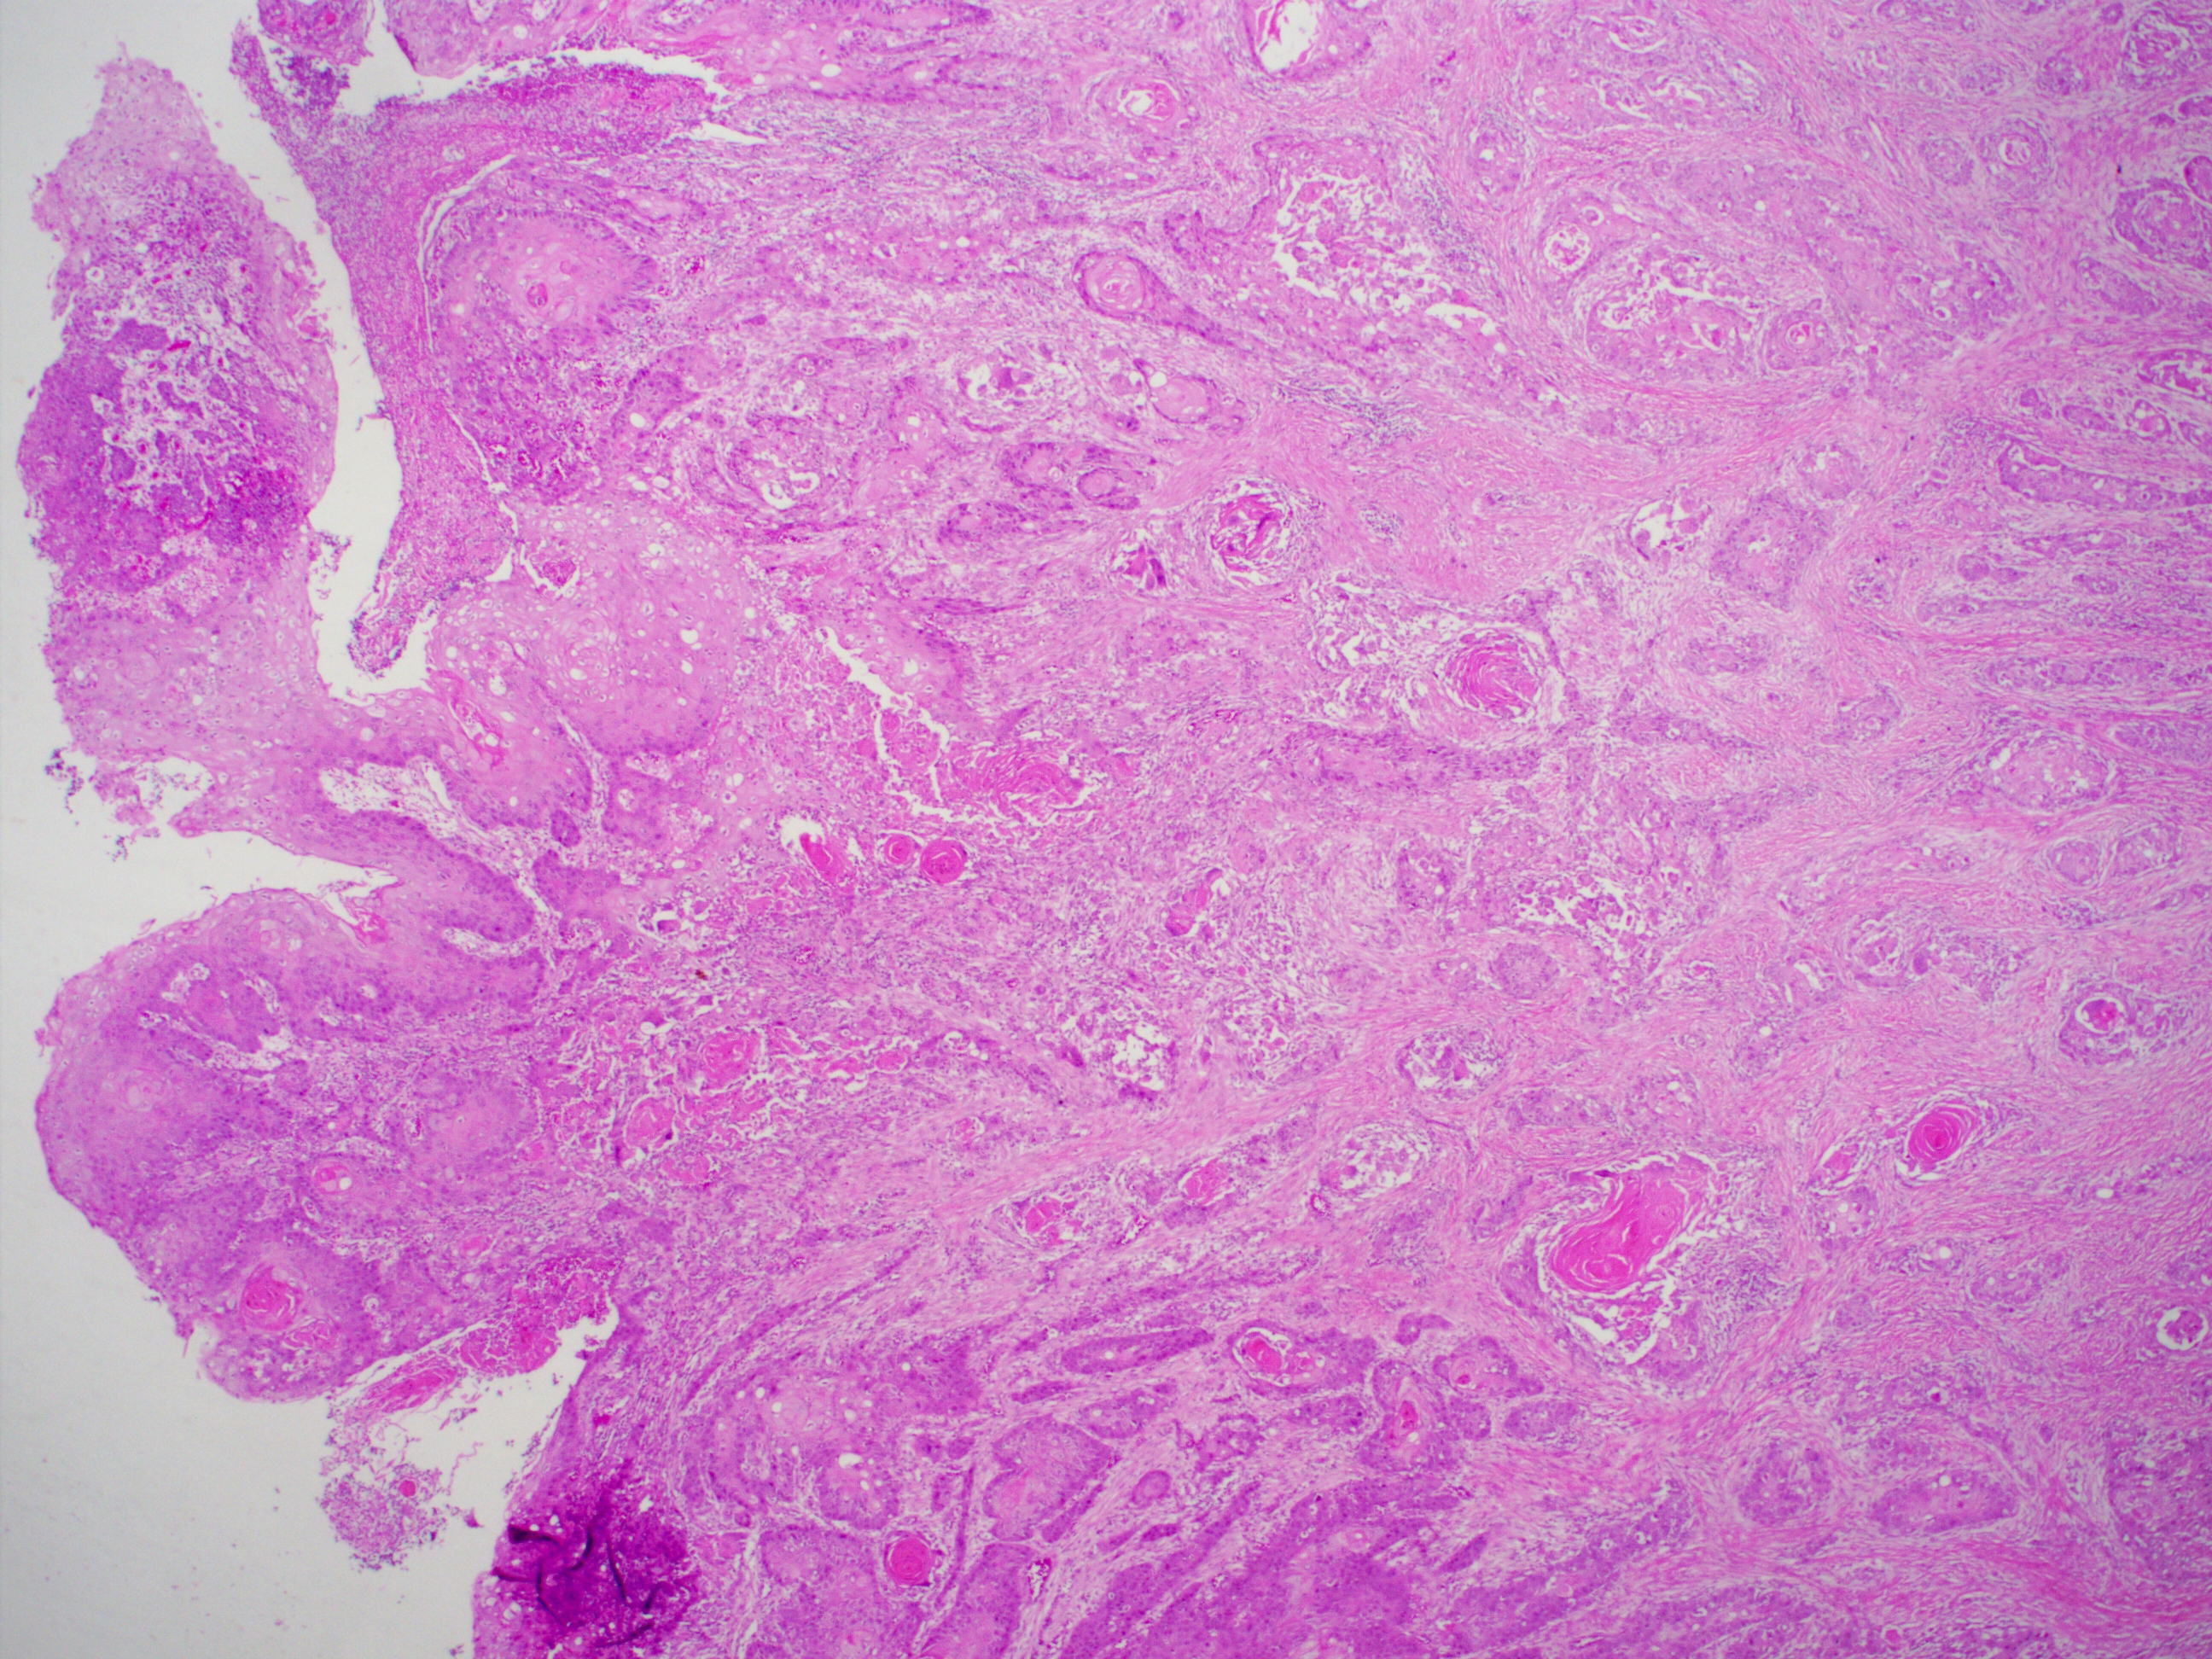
Image 1: H&E stain, total magnification 20×.
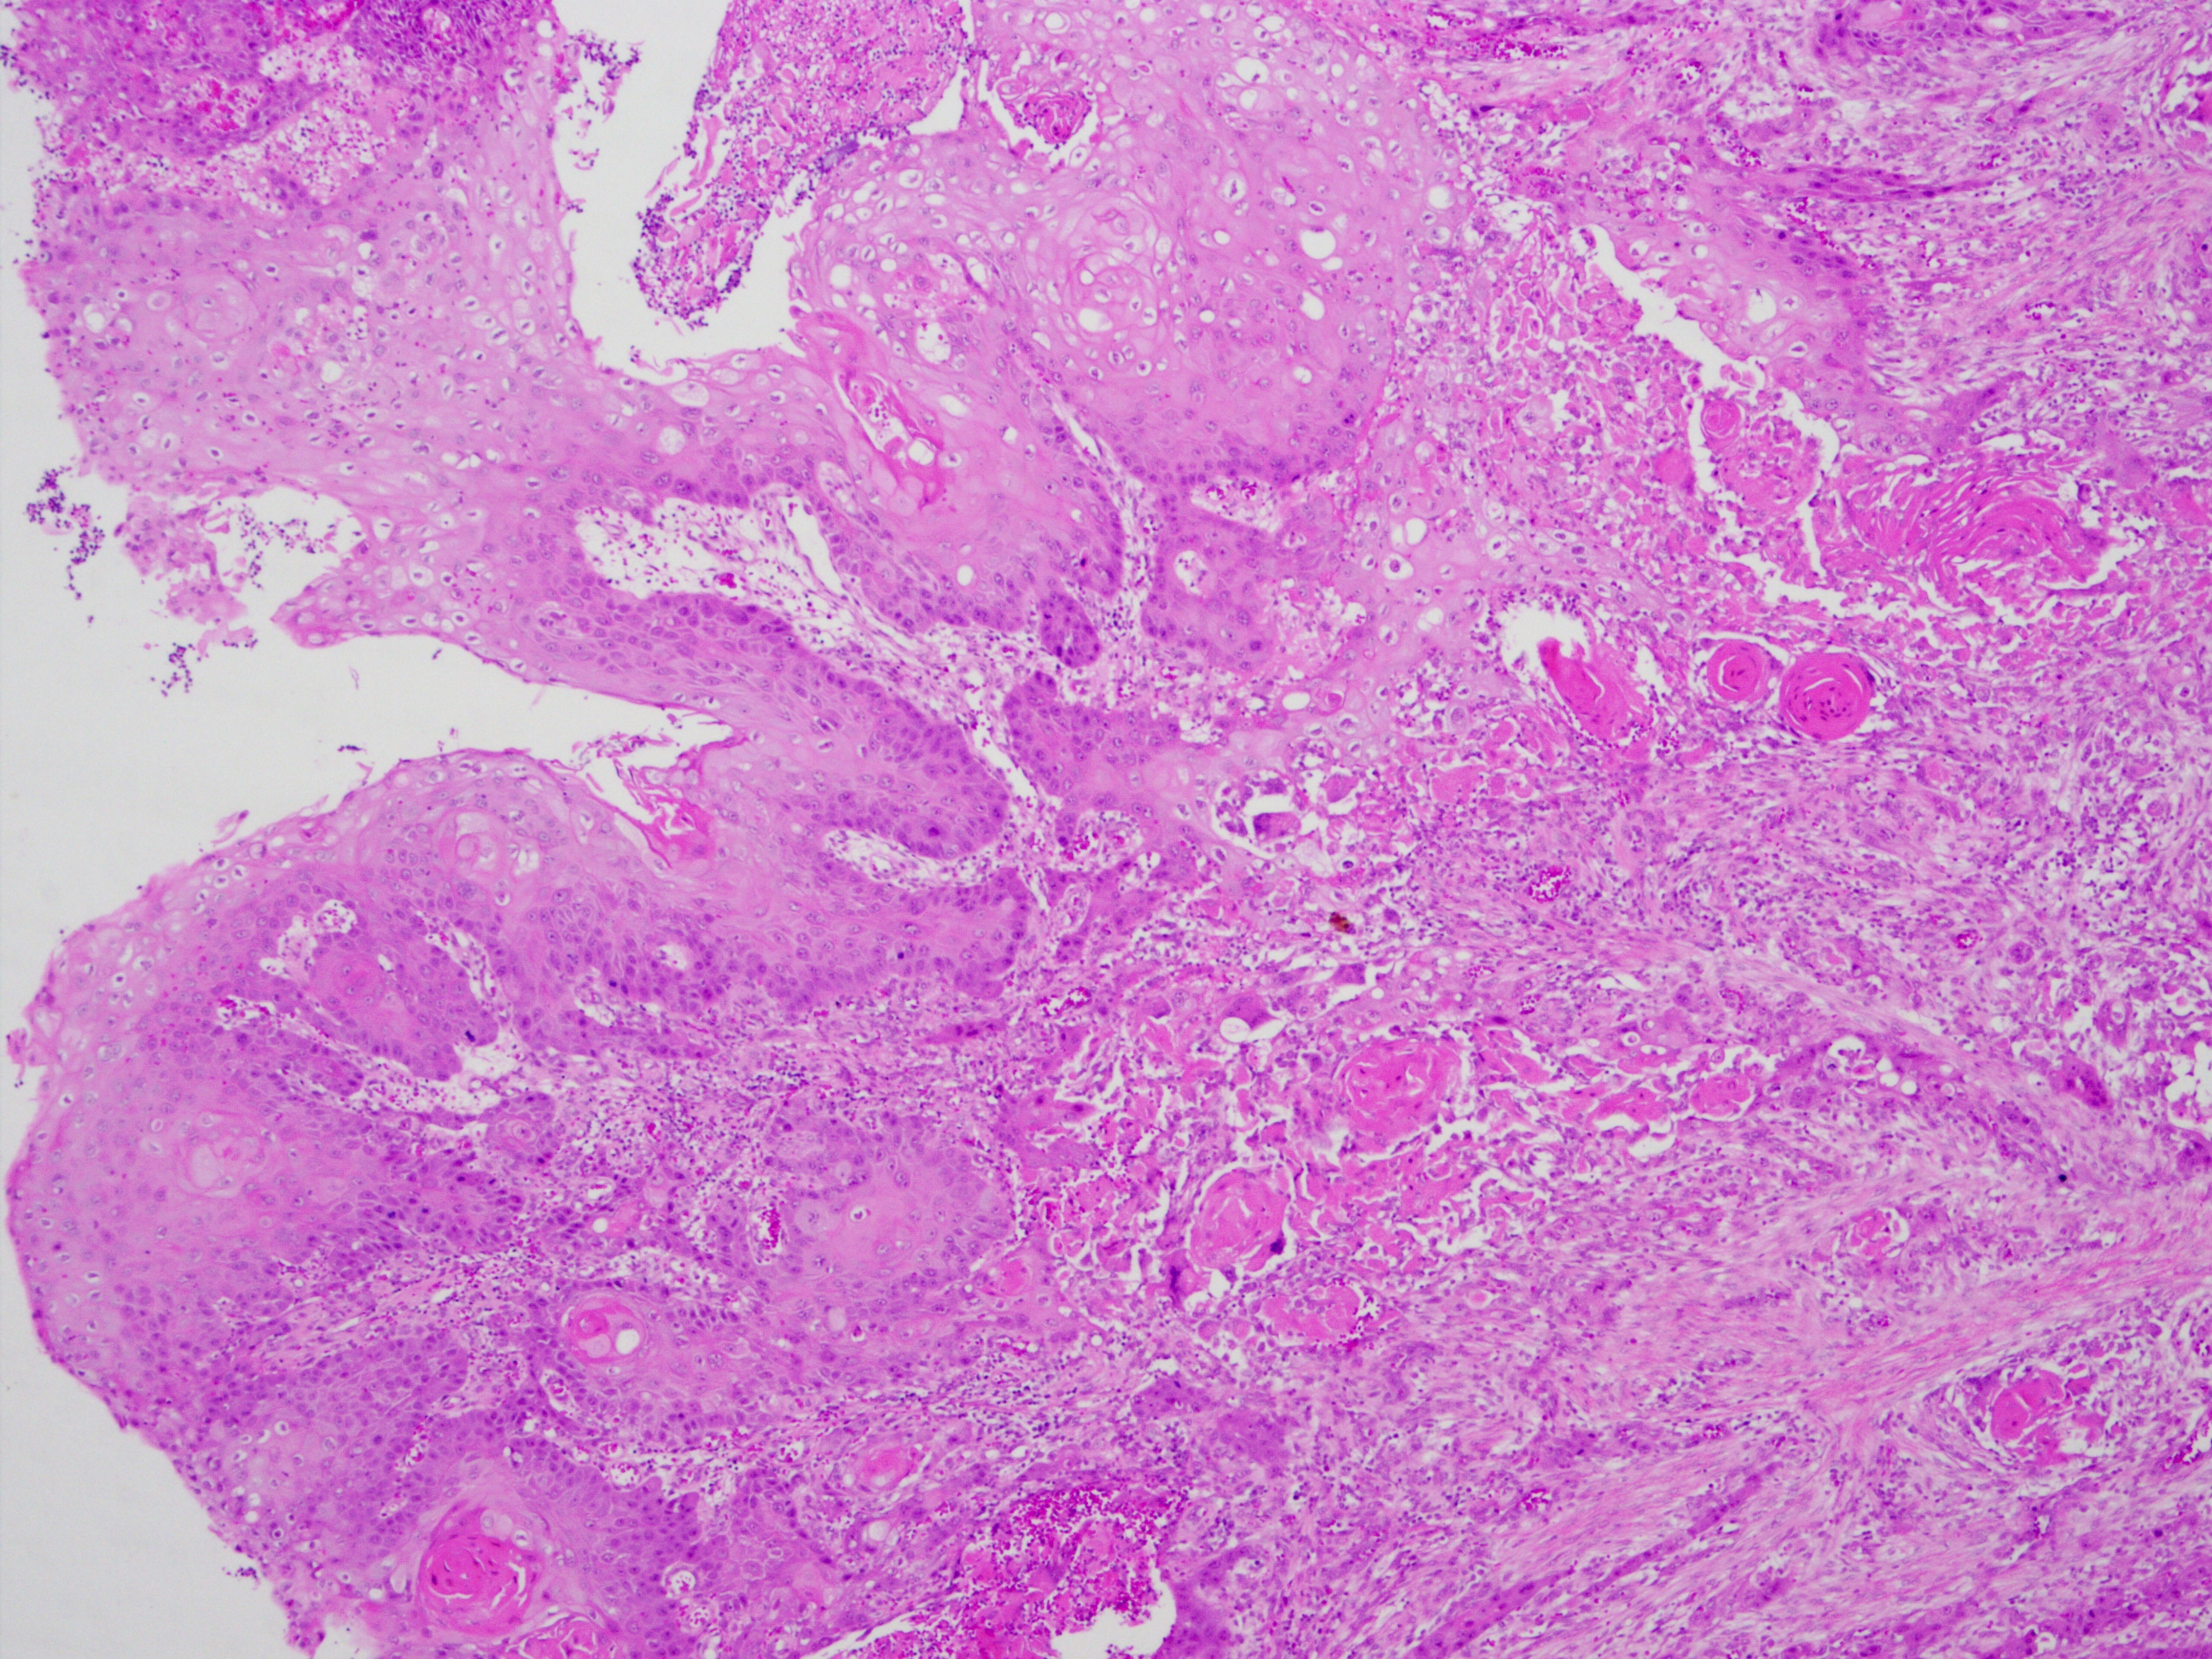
Image 2: H&E stain, total magnification 40×.
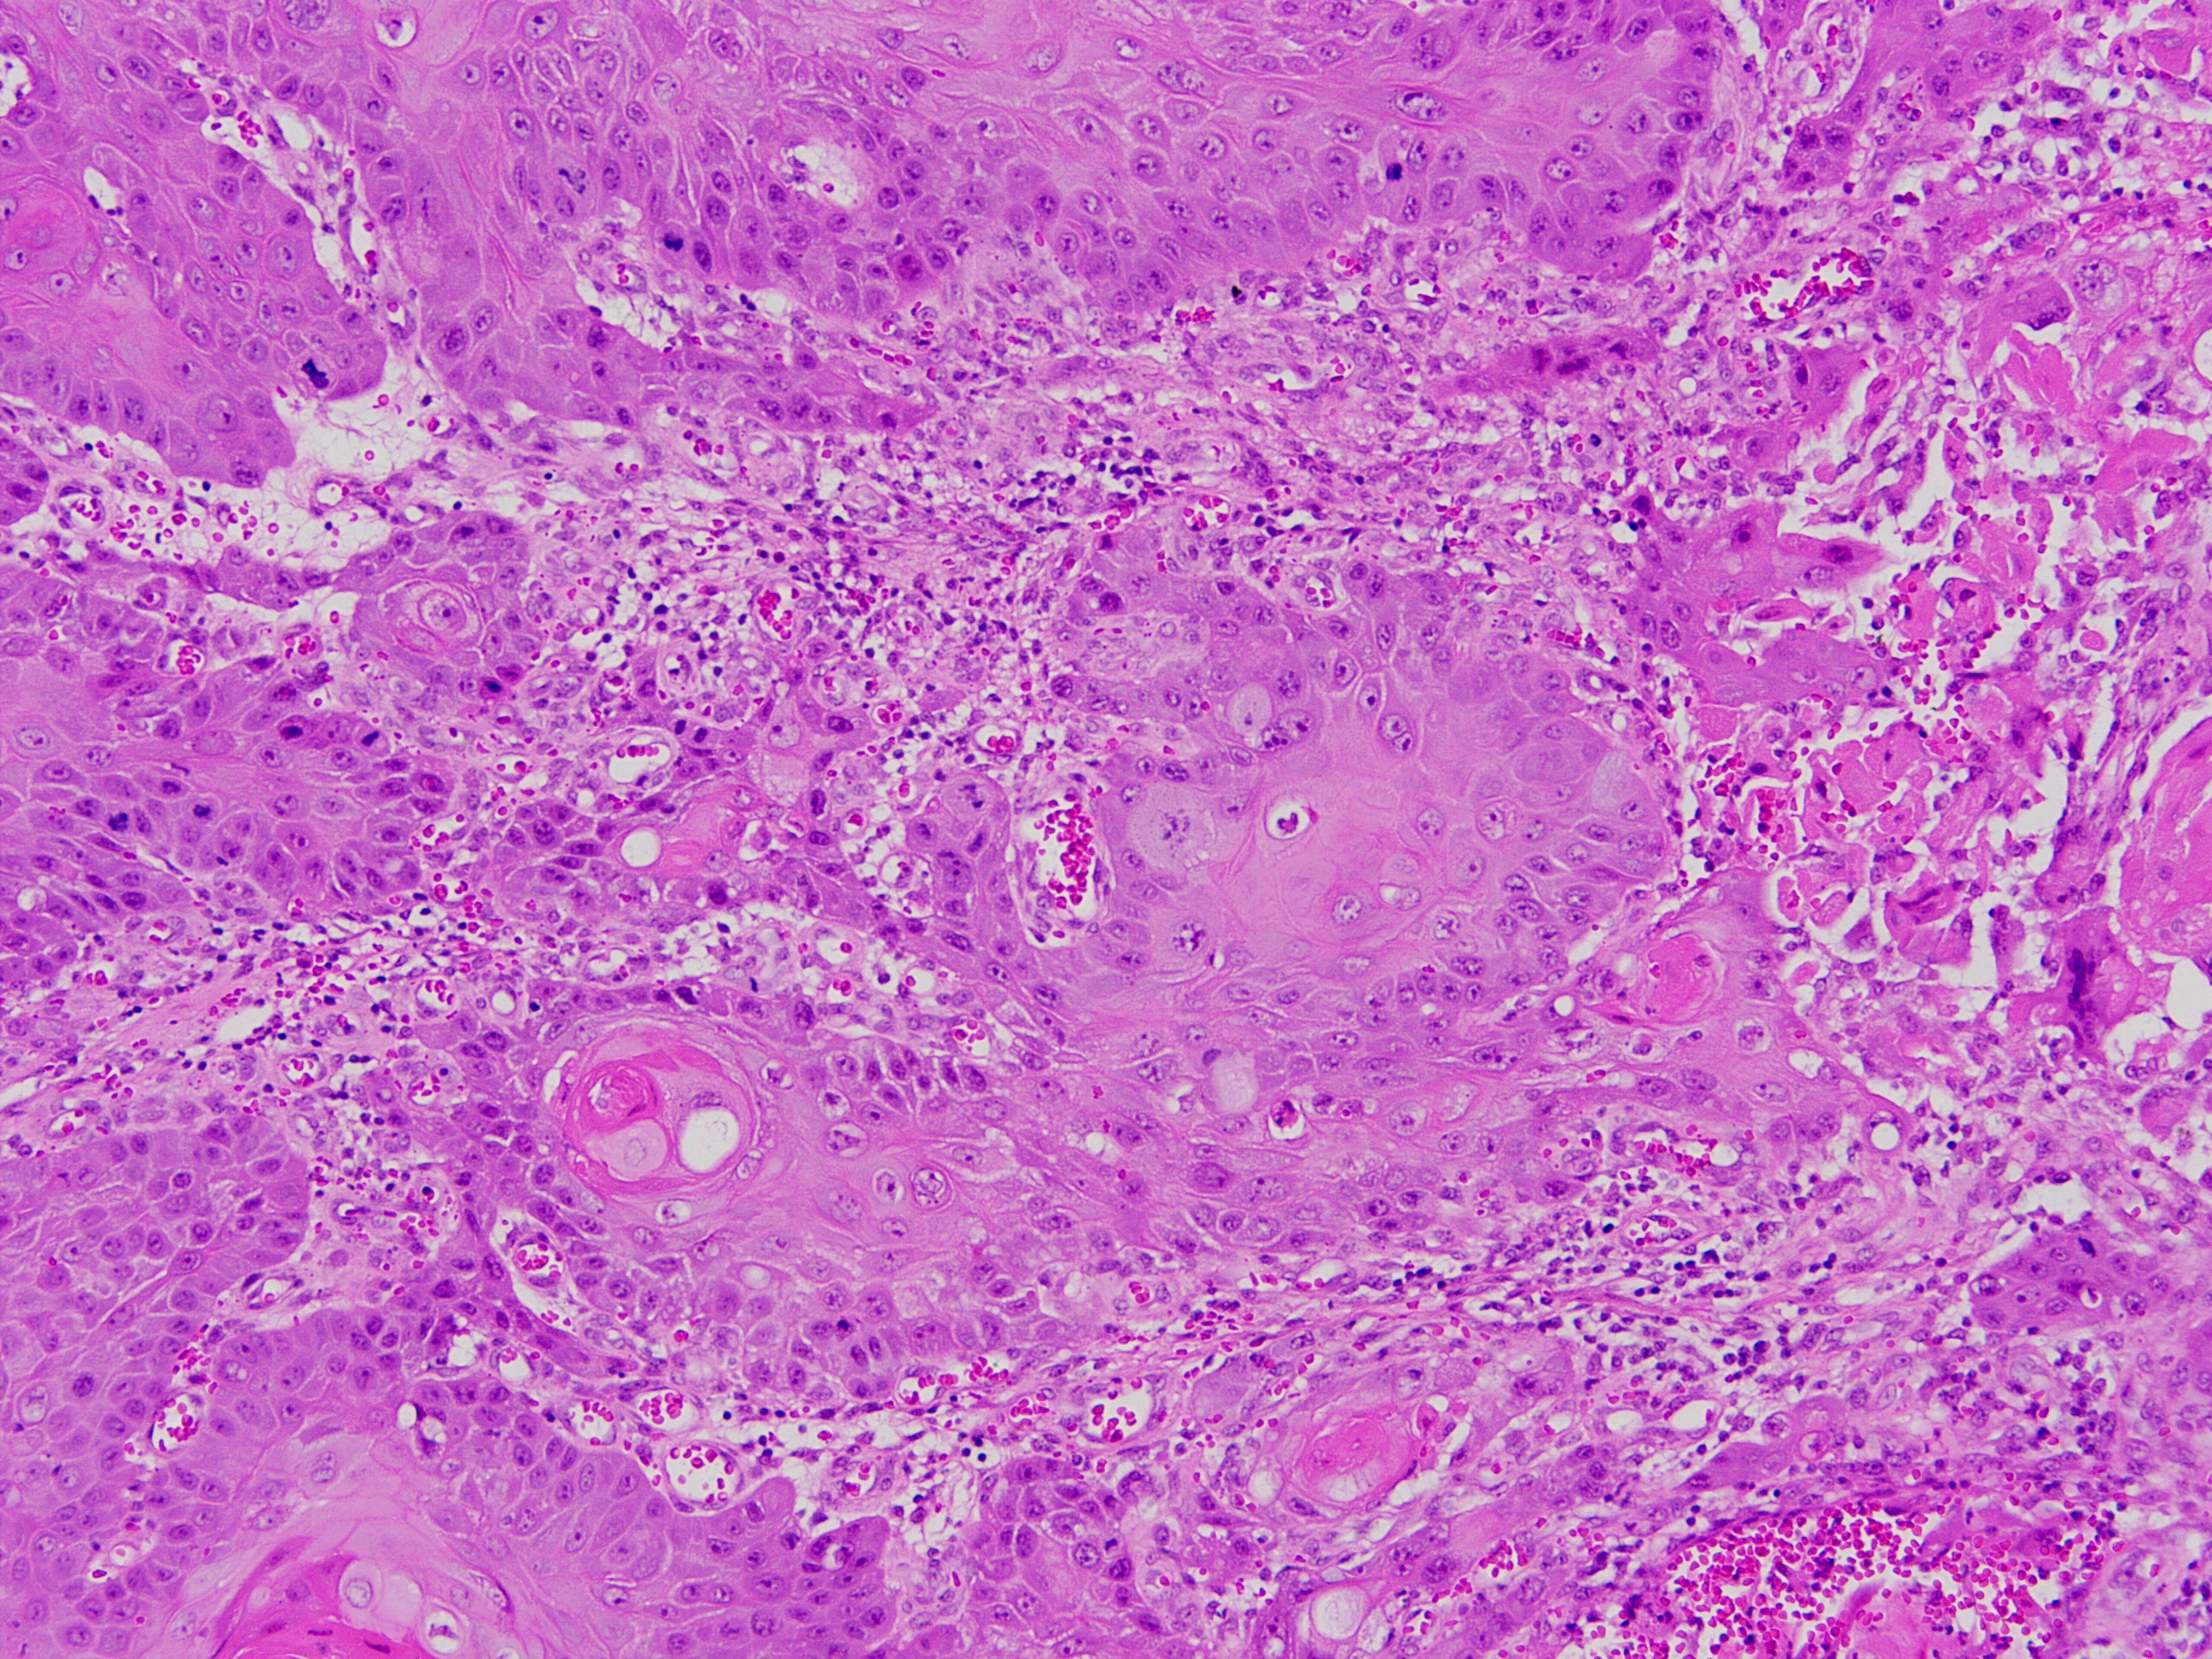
Image 3: H&E stain, total magnification 100×.
Paraffin section from the gingiva or jaw, H&E: three microscope photos from the tumor.
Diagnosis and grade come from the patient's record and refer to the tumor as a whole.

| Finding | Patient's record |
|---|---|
| Diagnosis | oral squamous cell carcinoma |
| Differentiation | moderately differentiated |